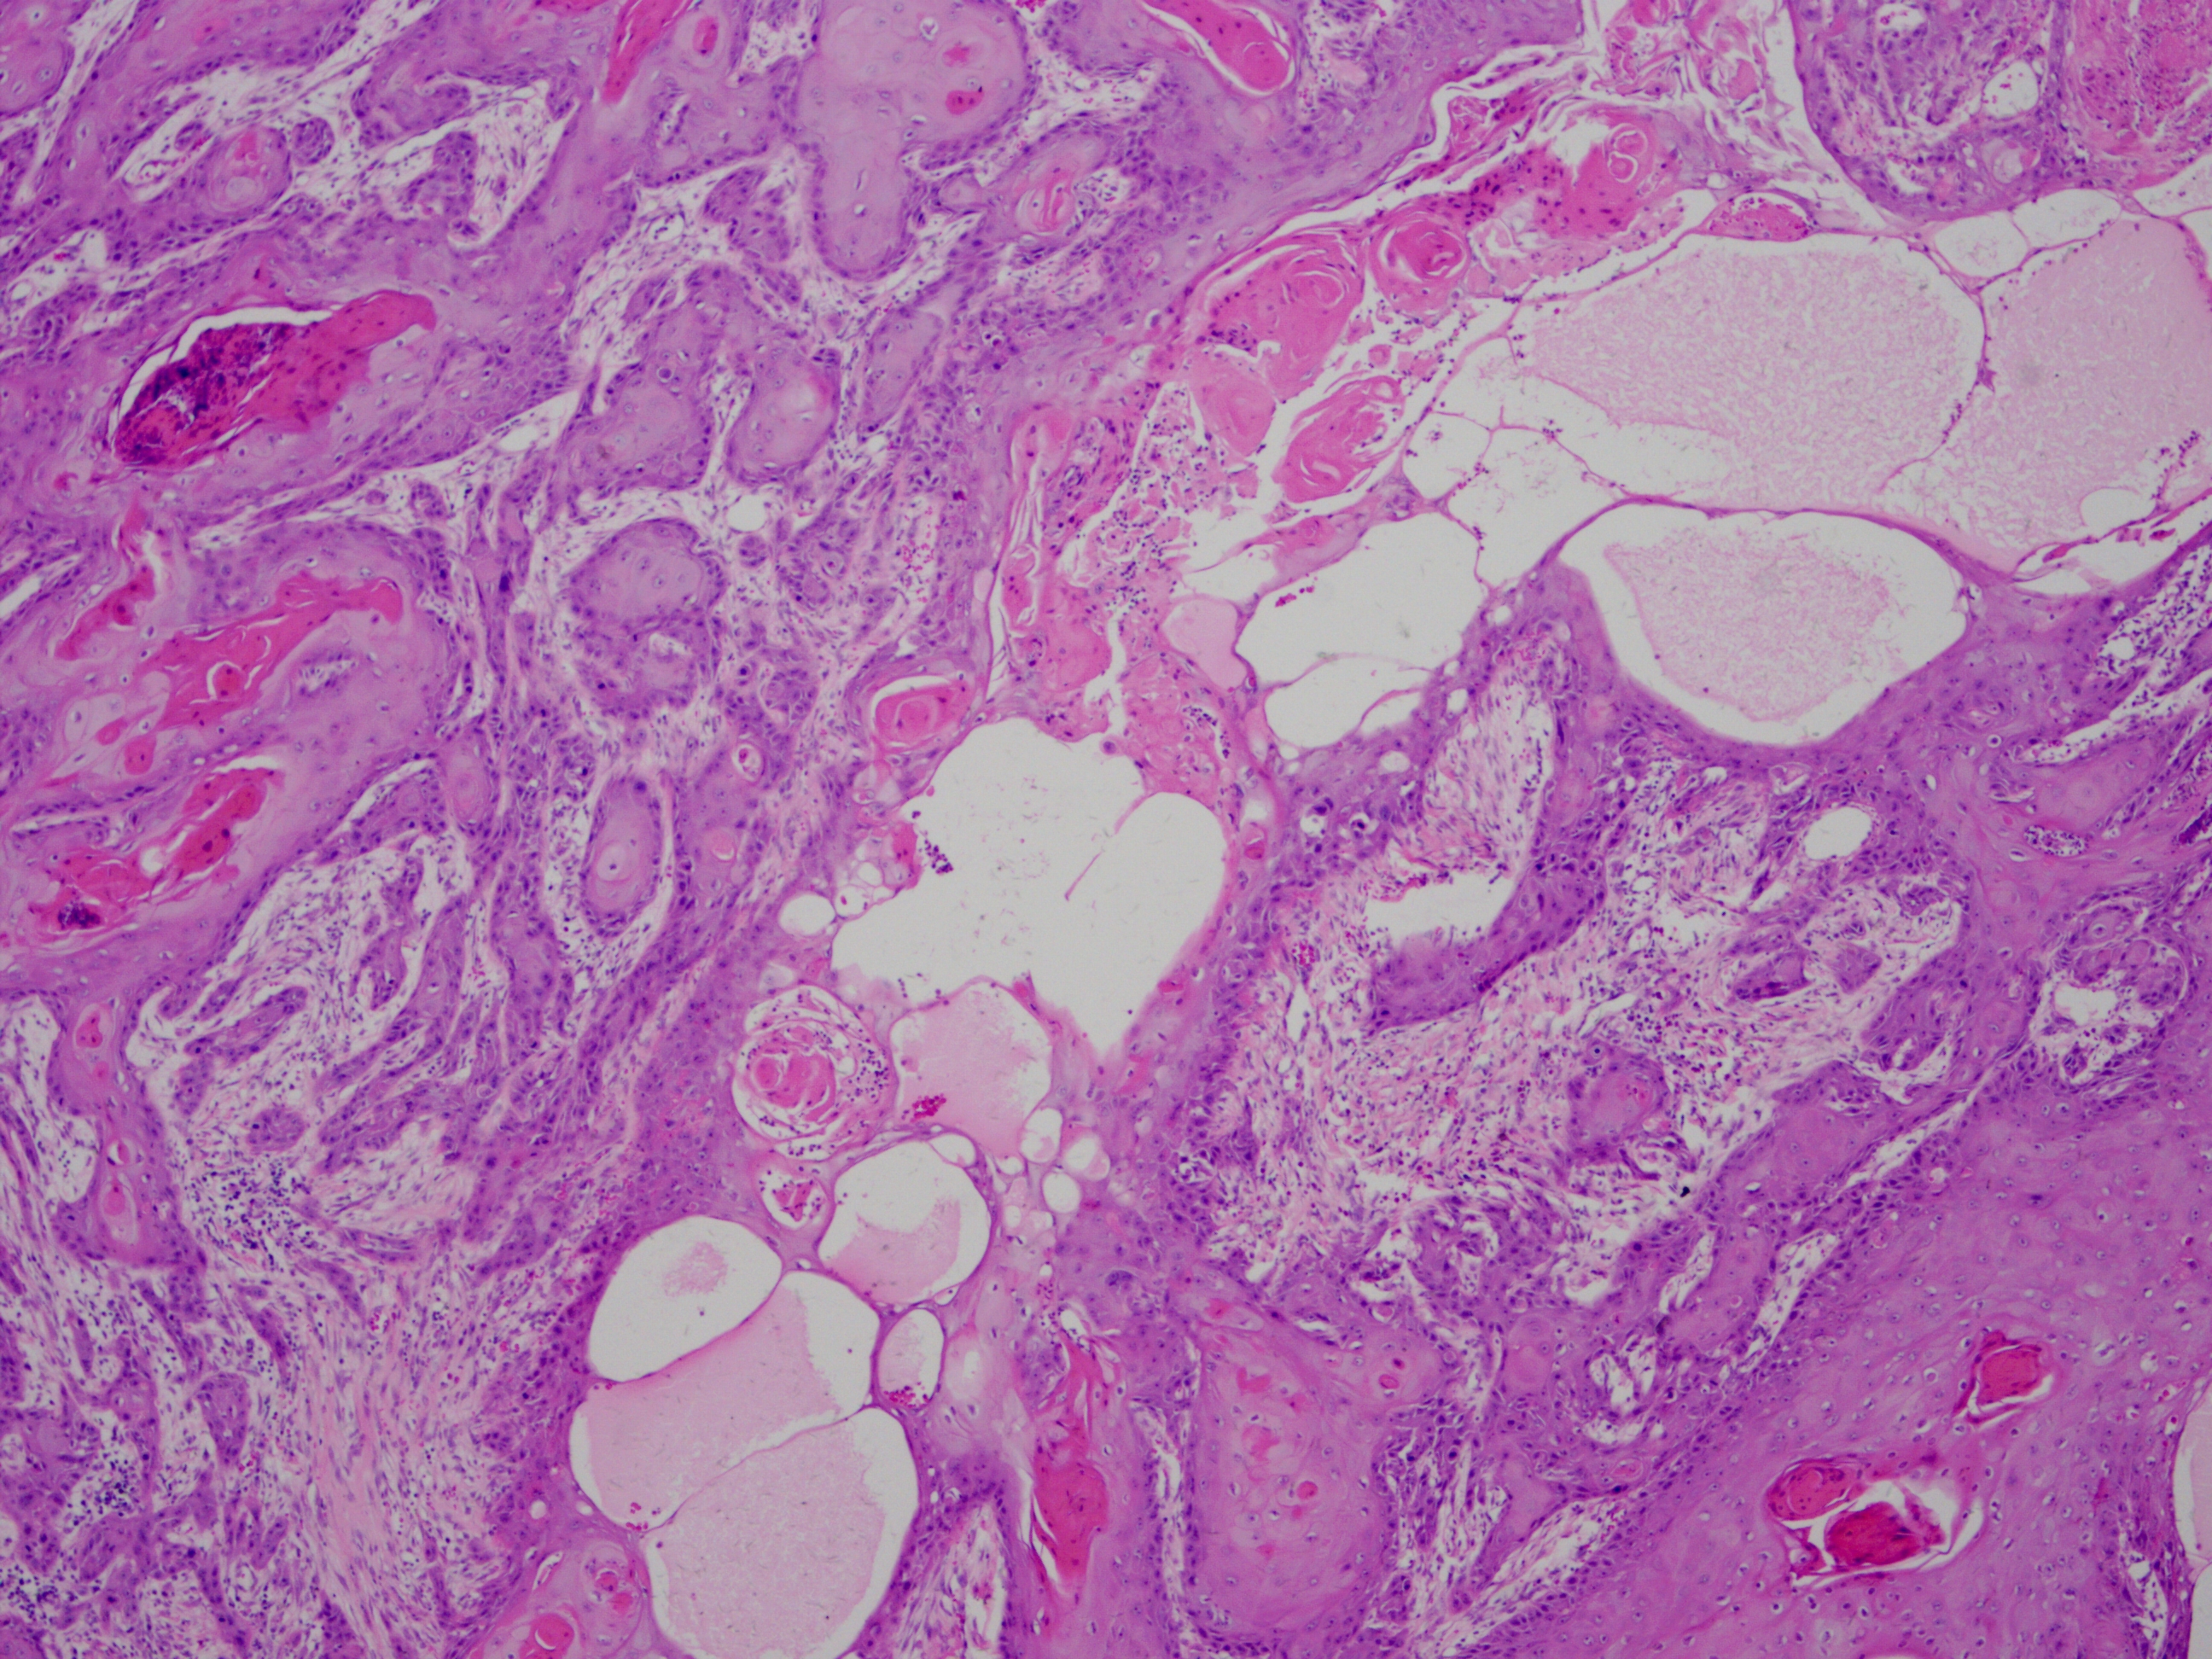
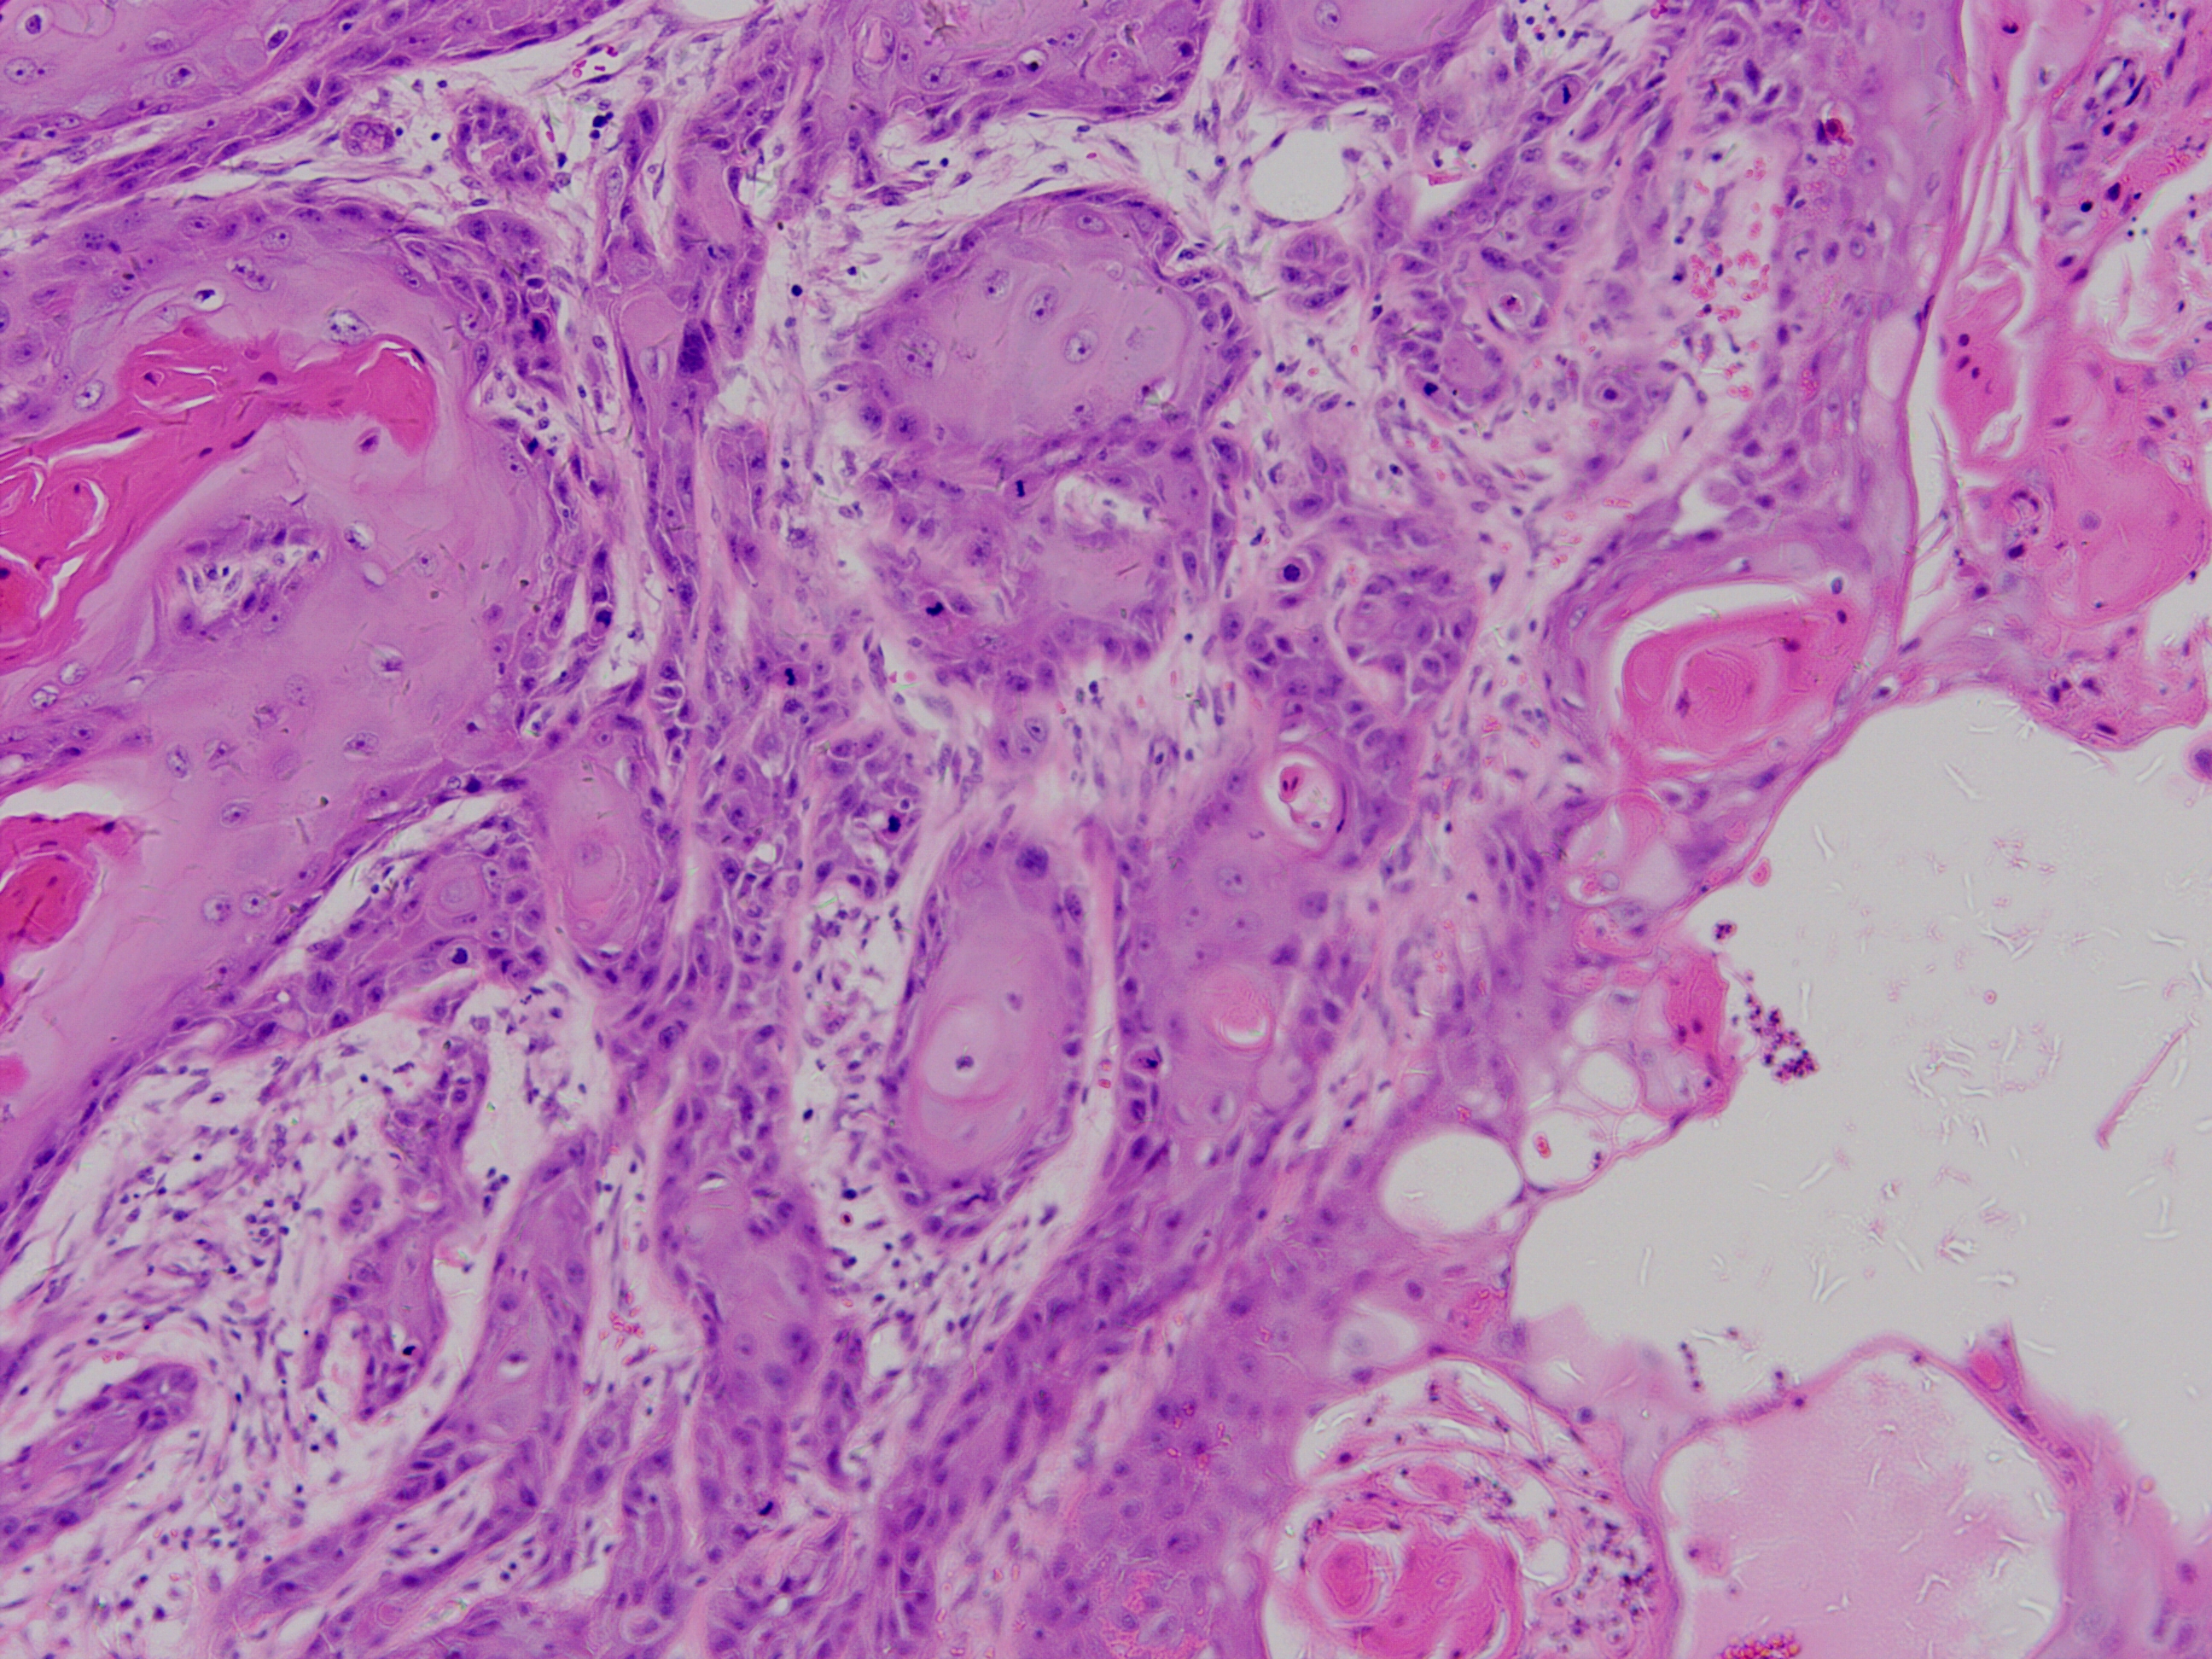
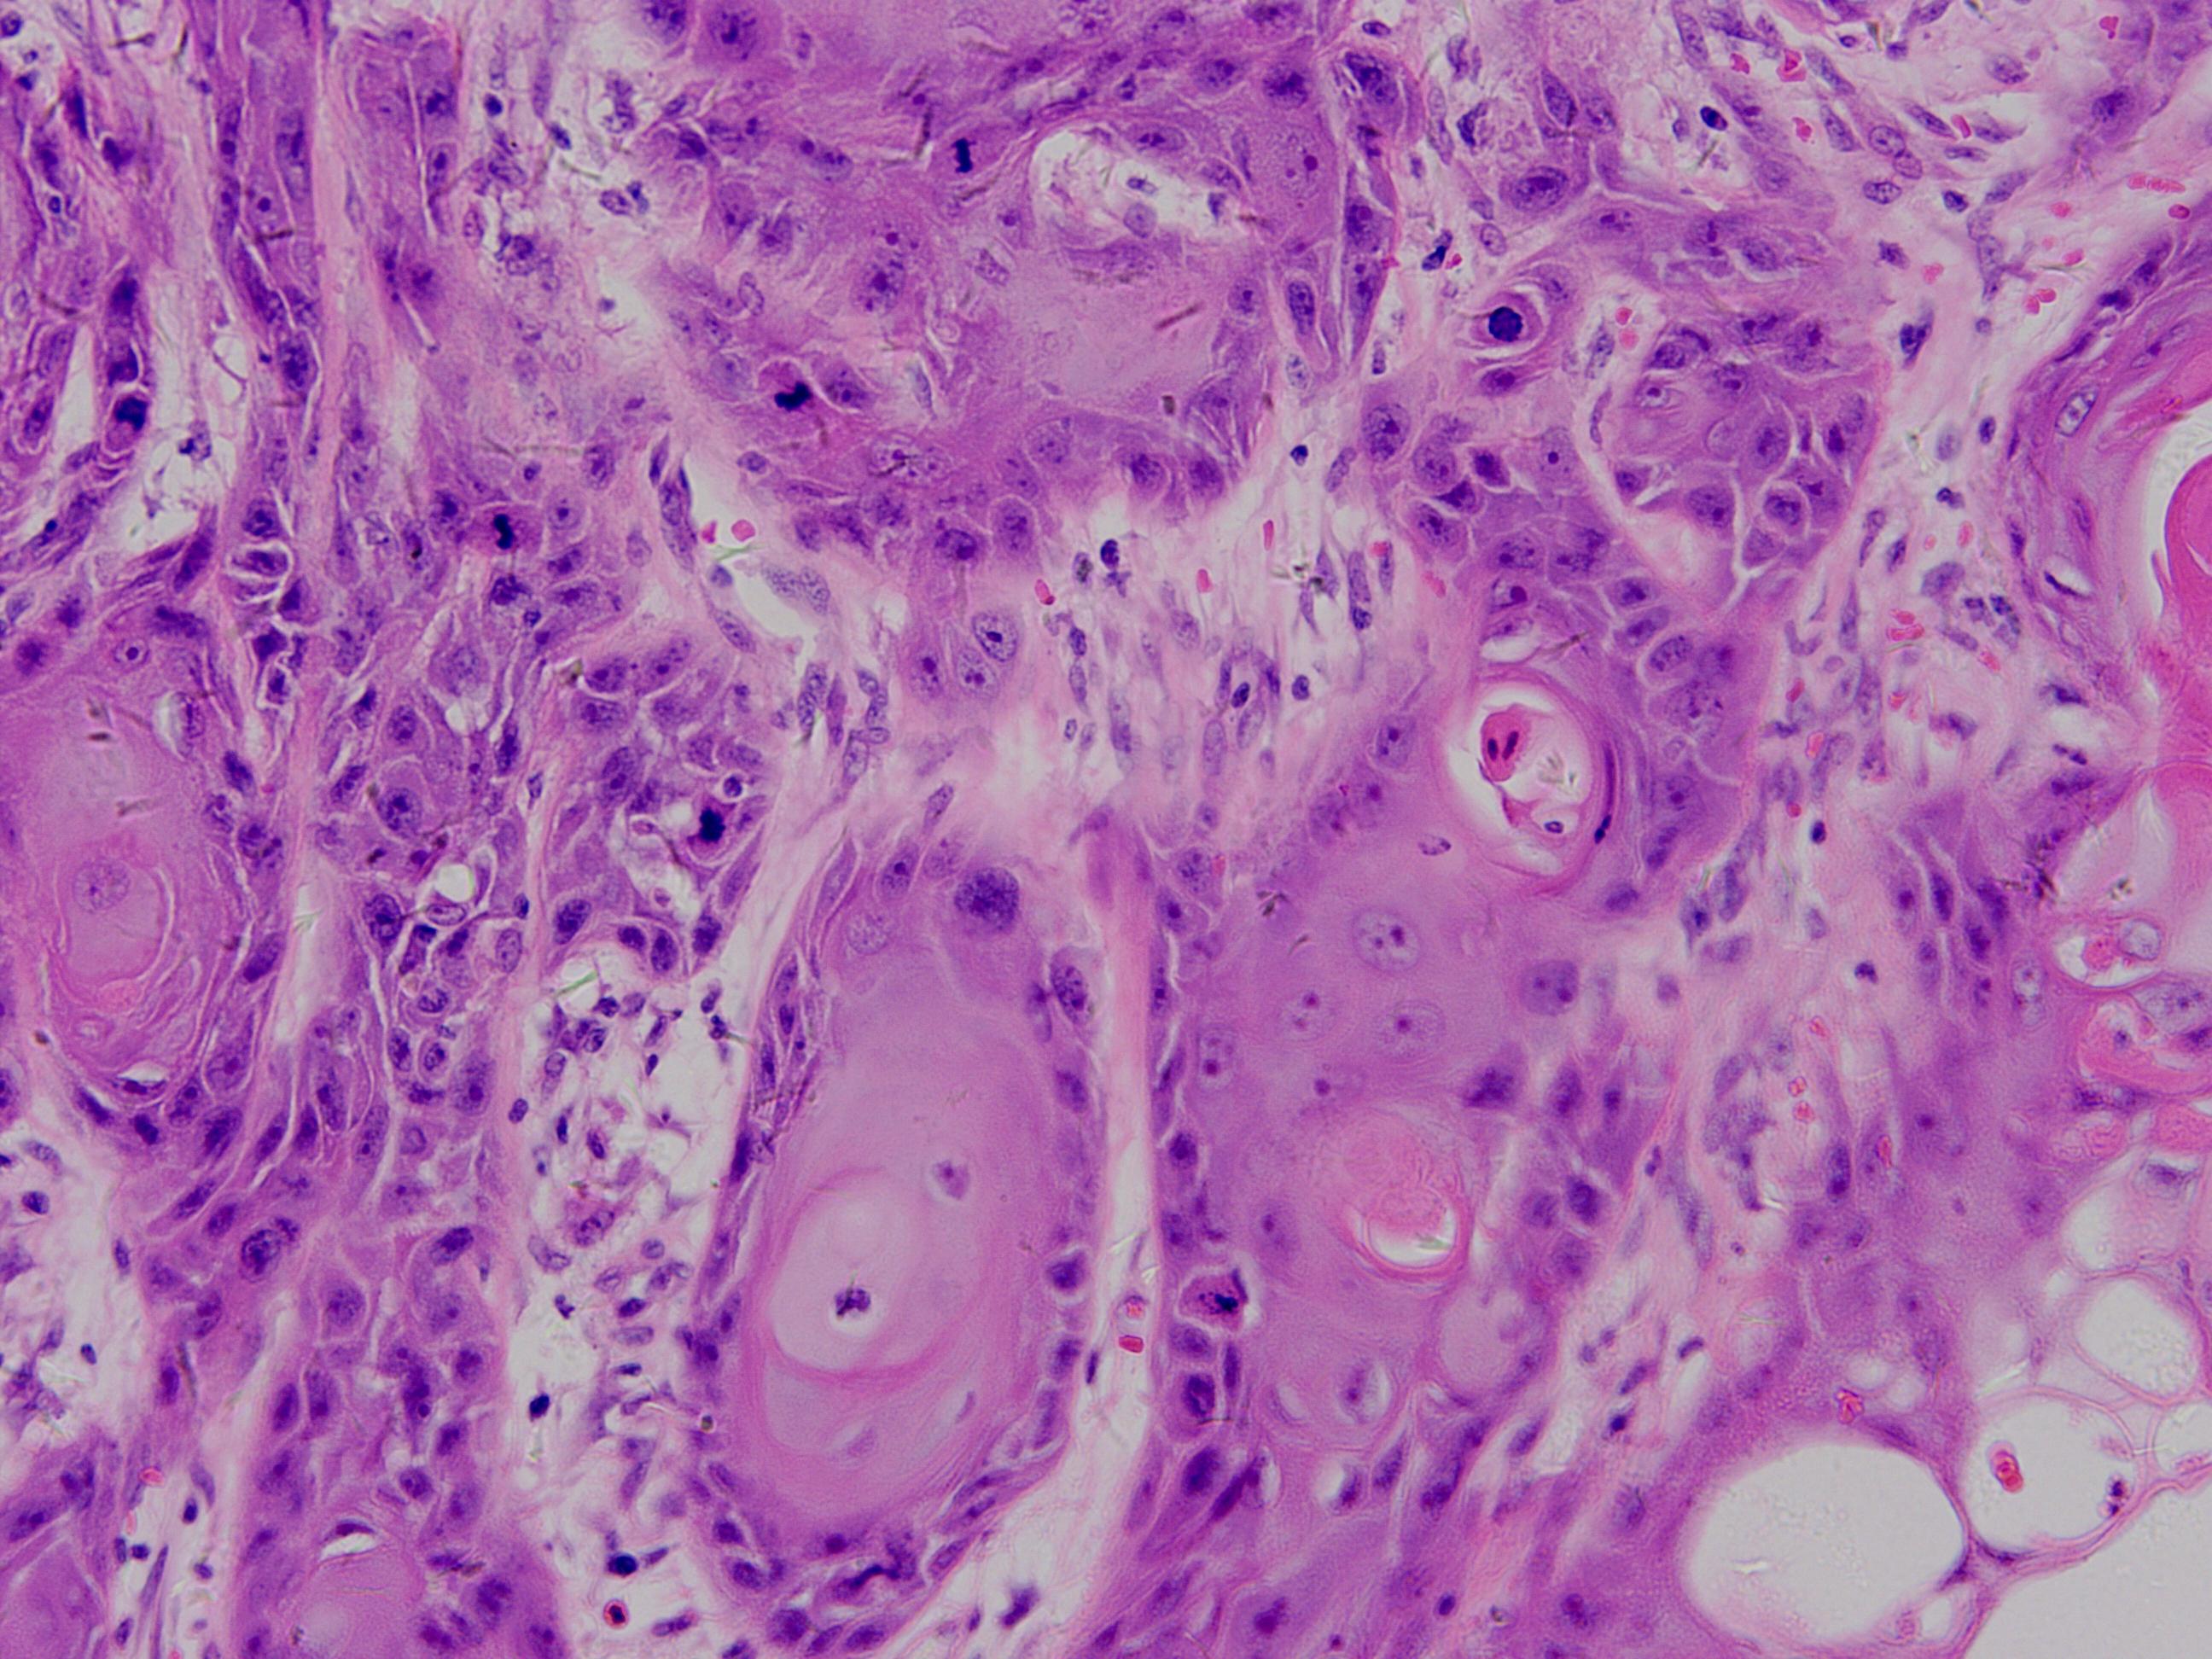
Histology of a lesion of the gingiva or jaw (H&E). The pathologist photographed the center of the lesion at total magnifications of 40×, 100× and 200×, in that order.
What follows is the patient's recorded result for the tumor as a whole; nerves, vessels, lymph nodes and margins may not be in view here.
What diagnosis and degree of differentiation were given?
Oral squamous cell carcinoma, well differentiated.
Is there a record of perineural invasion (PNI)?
No.
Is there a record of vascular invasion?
No, none was recorded.
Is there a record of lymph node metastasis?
No, none was recorded.
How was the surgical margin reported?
Clear of tumor.